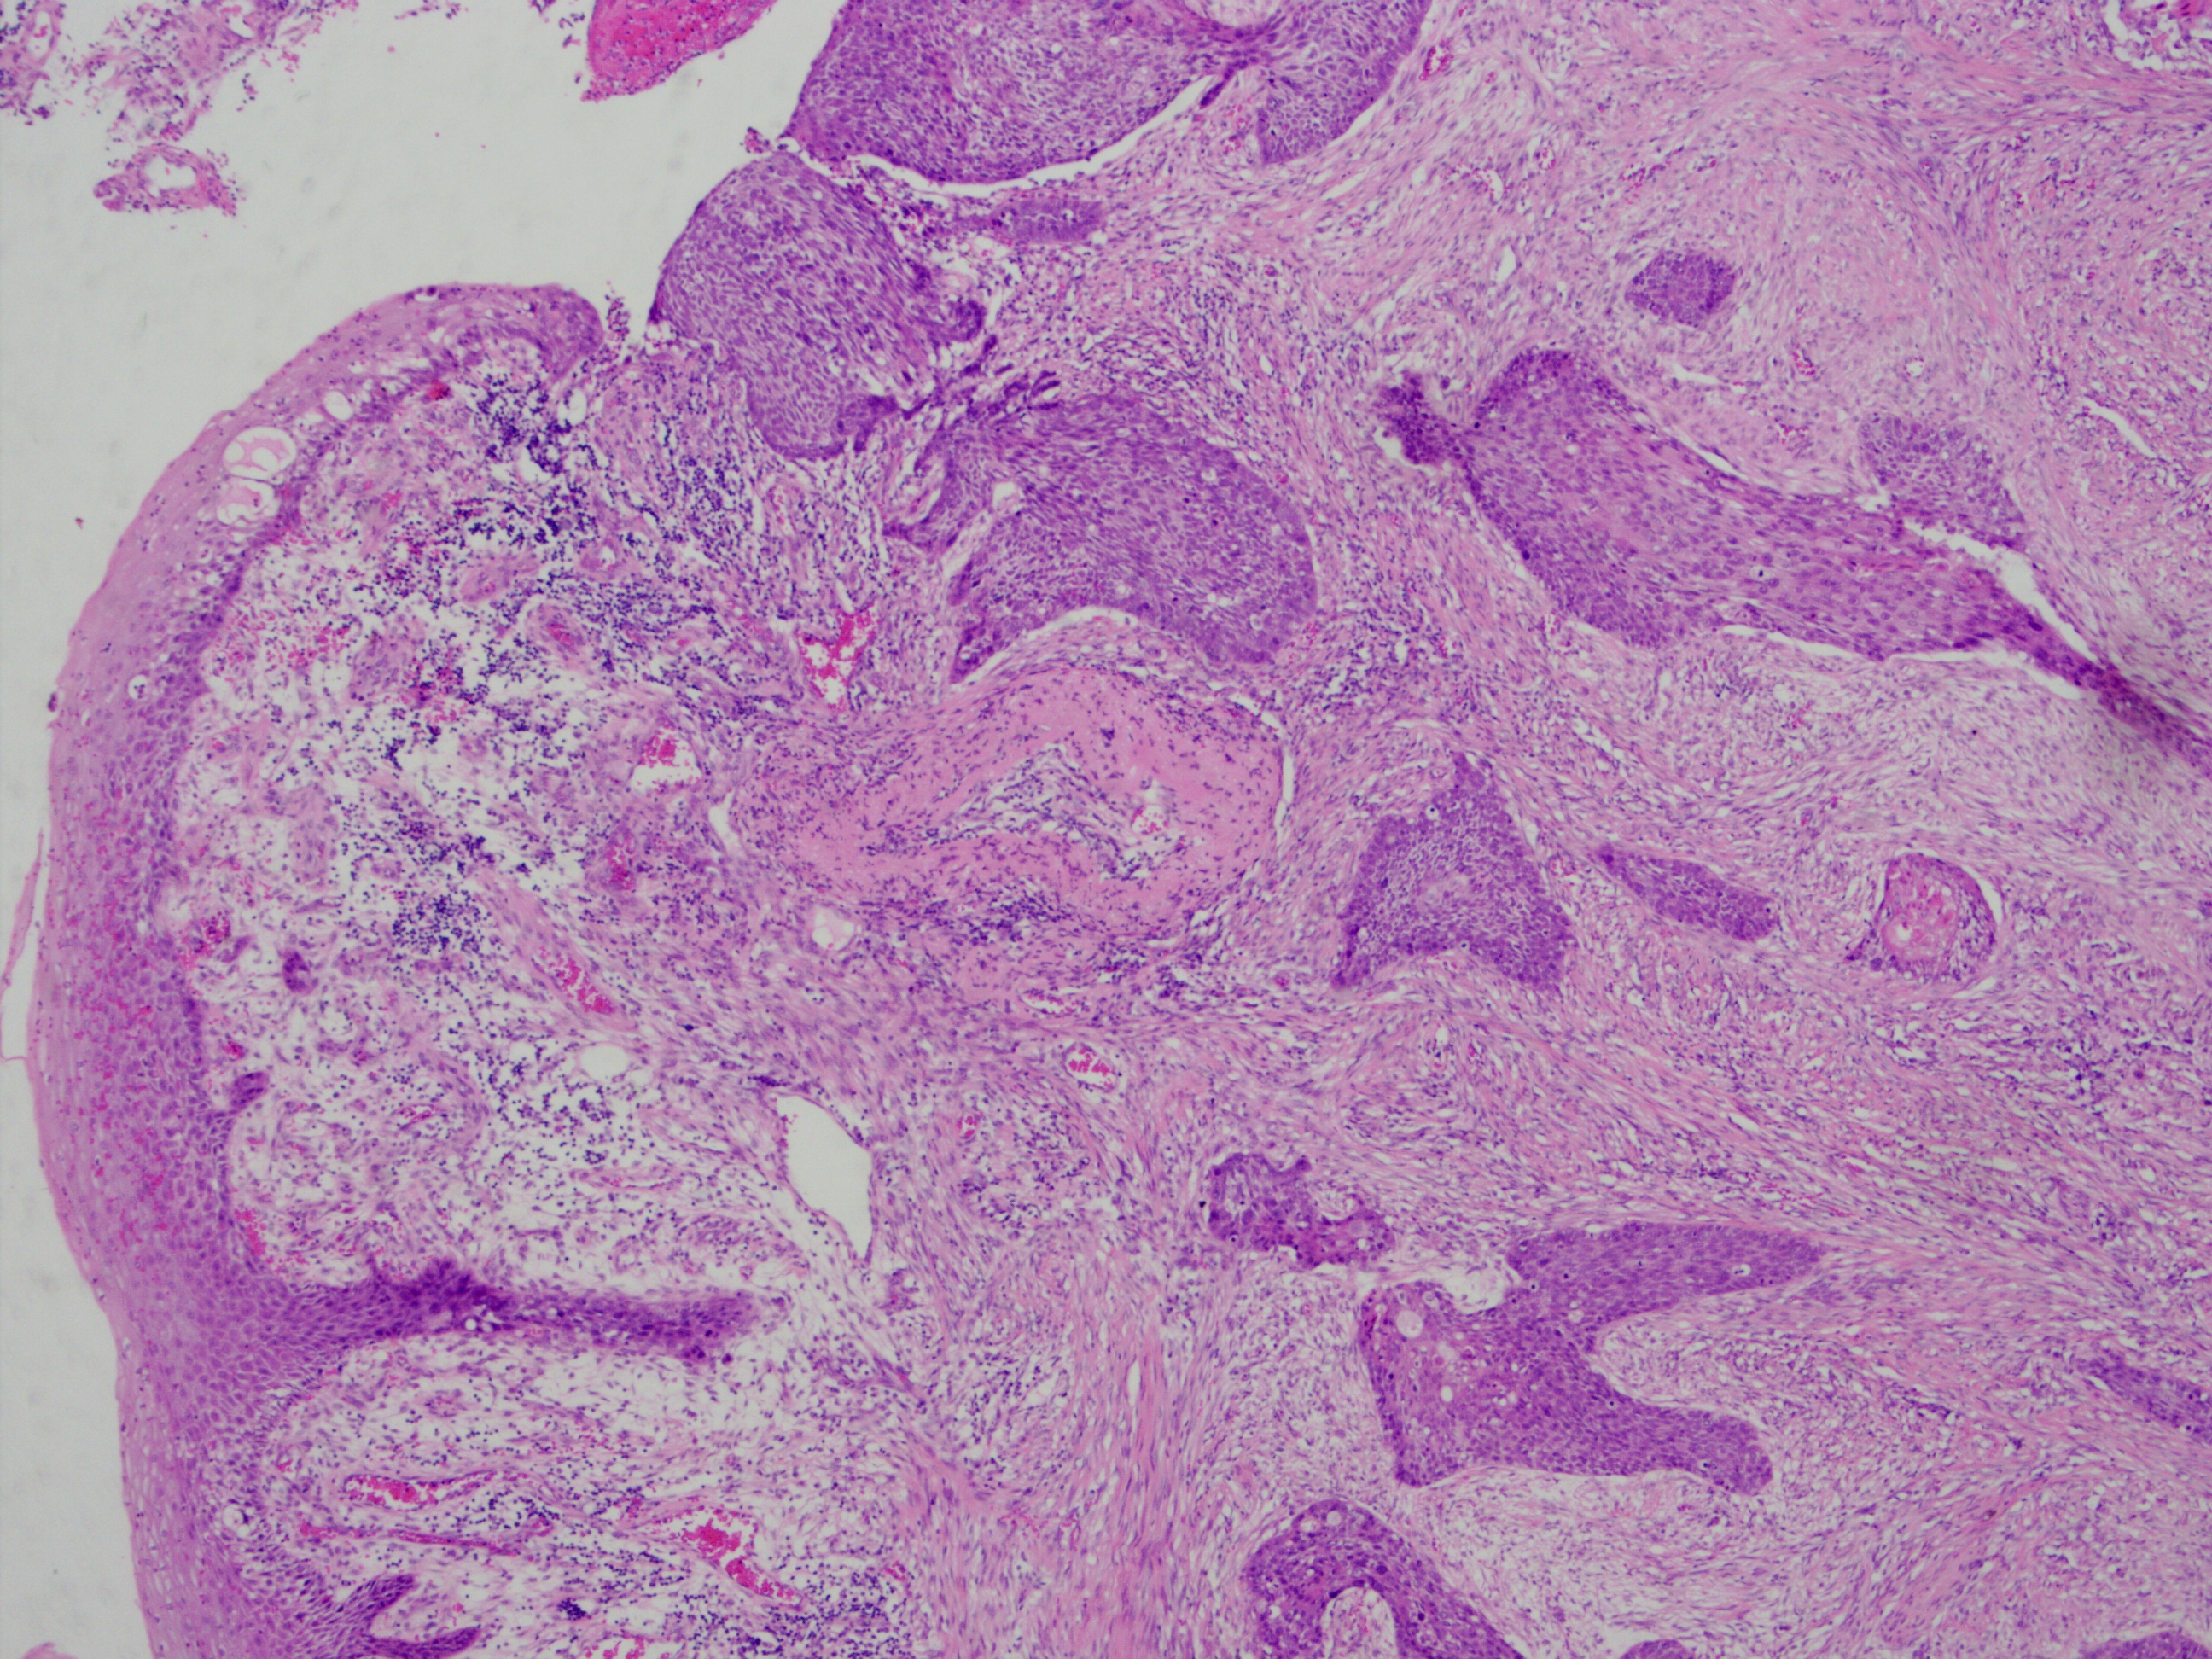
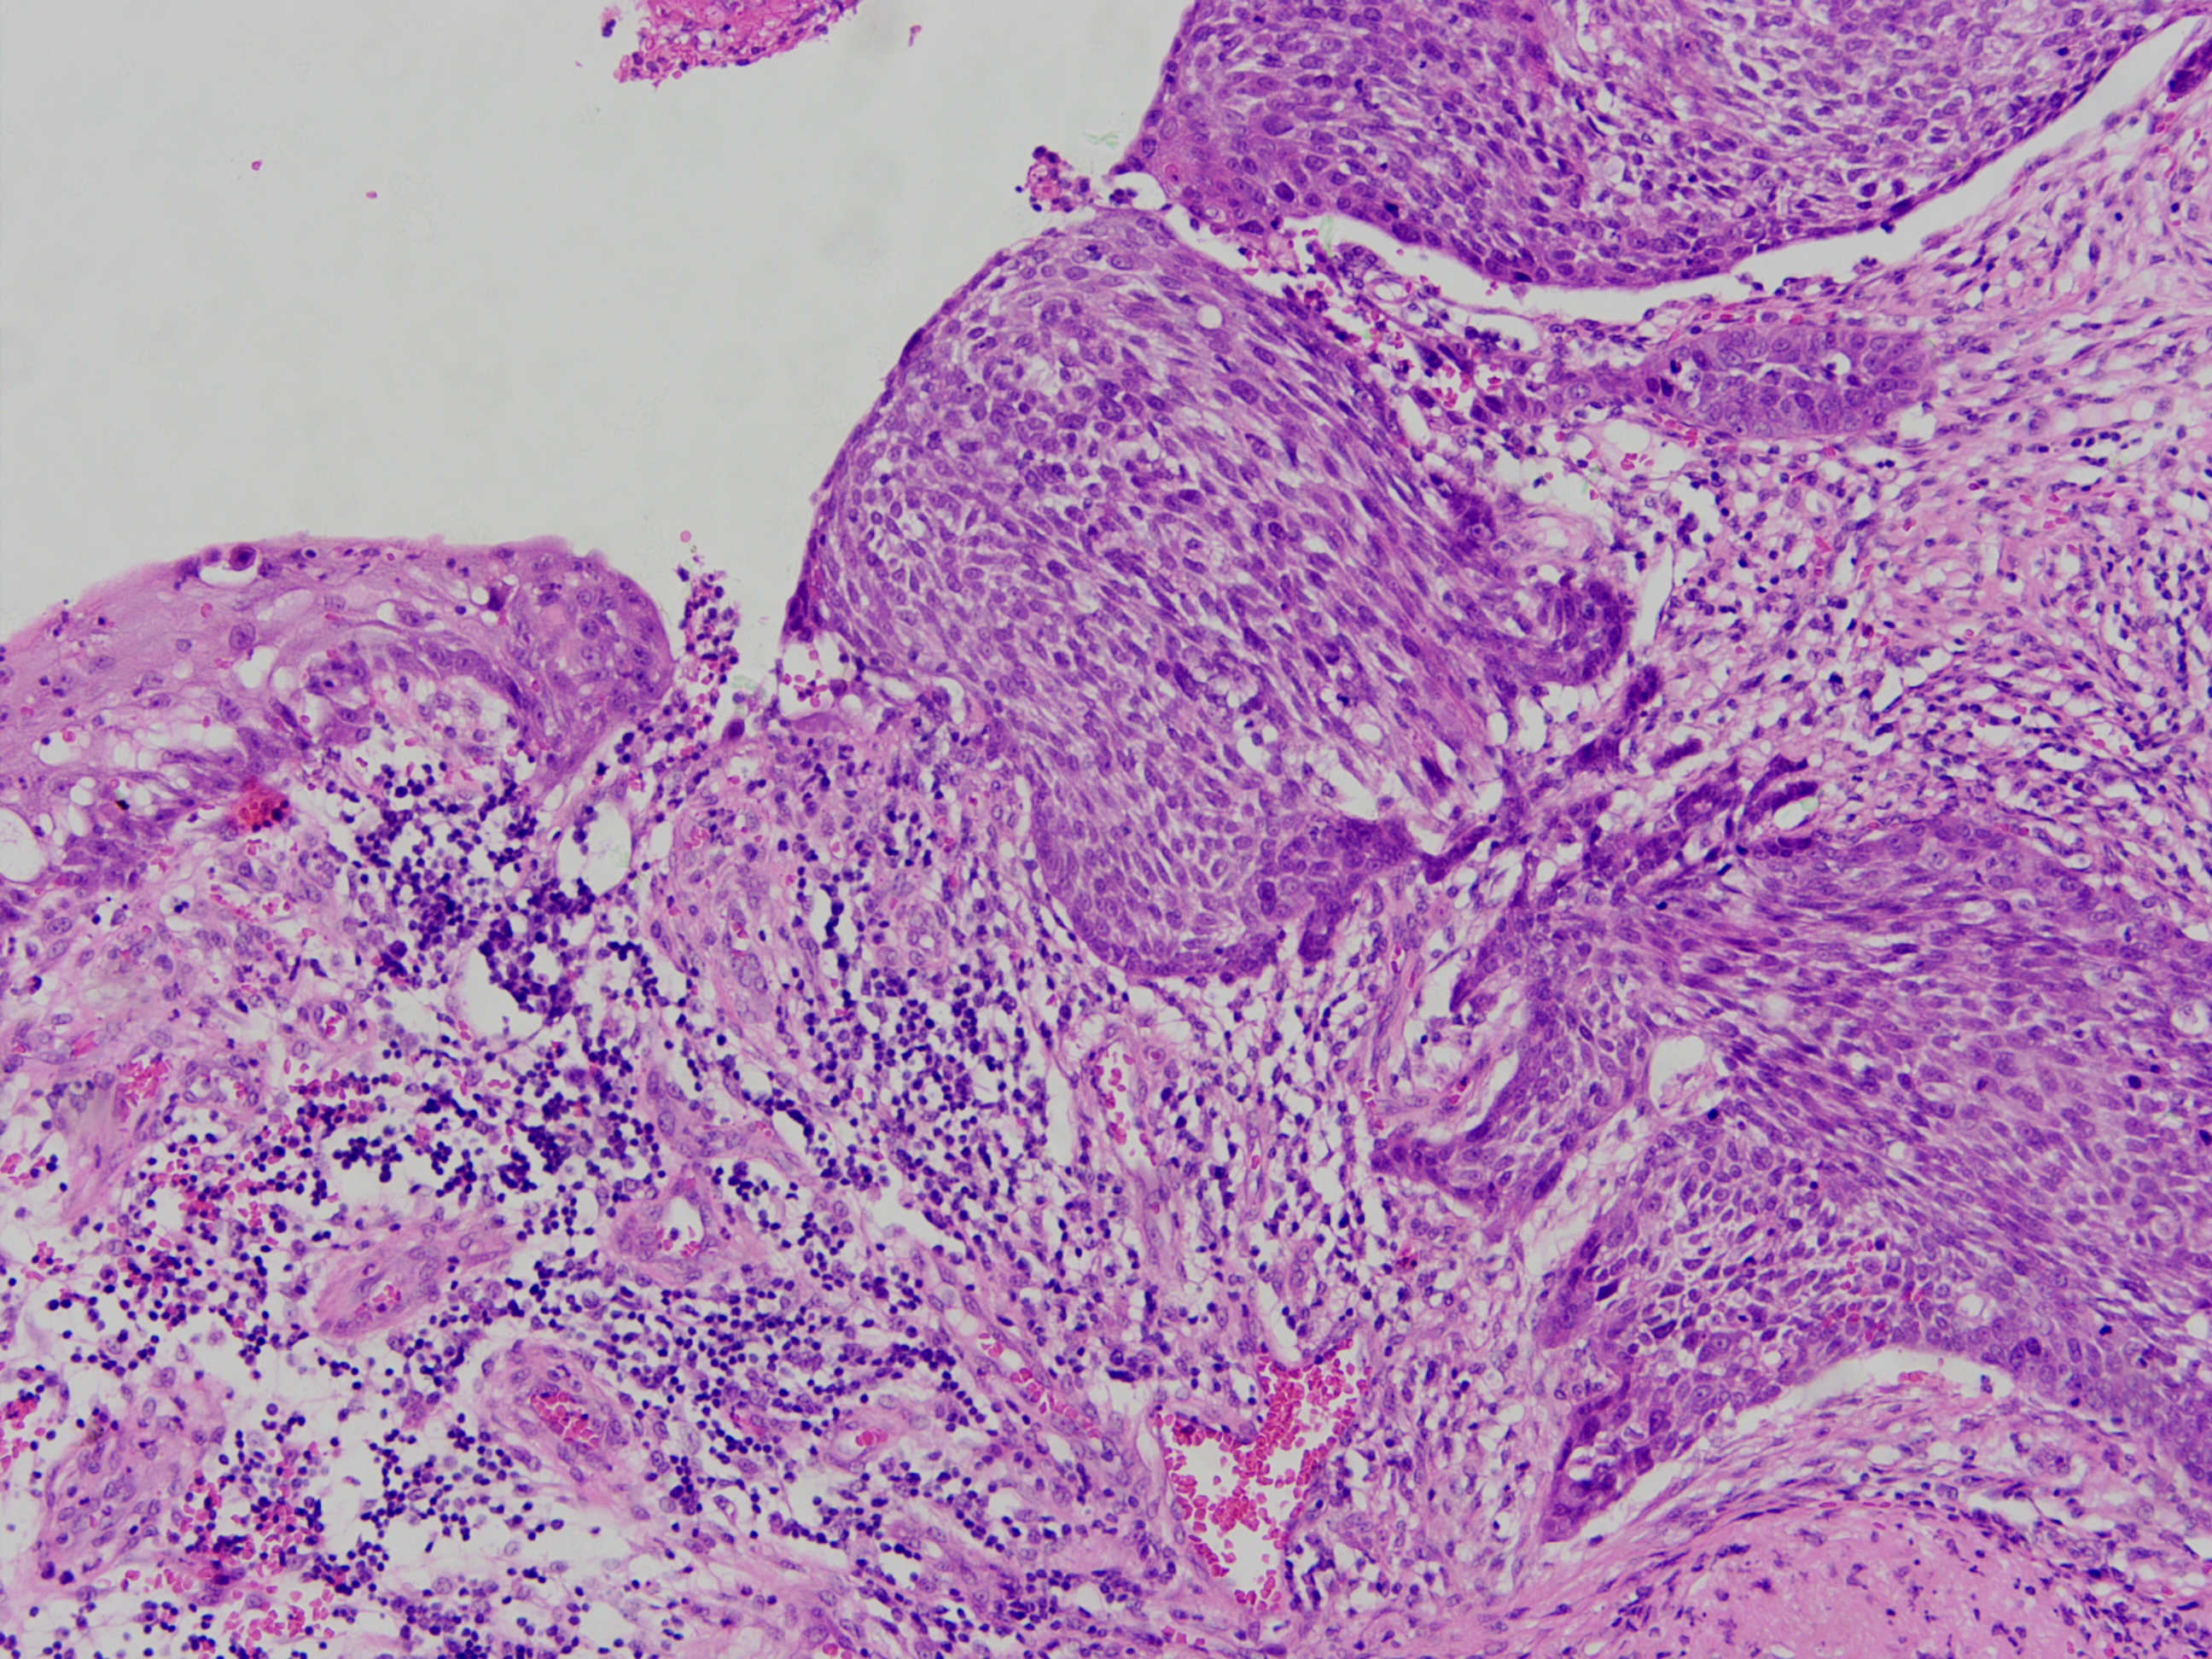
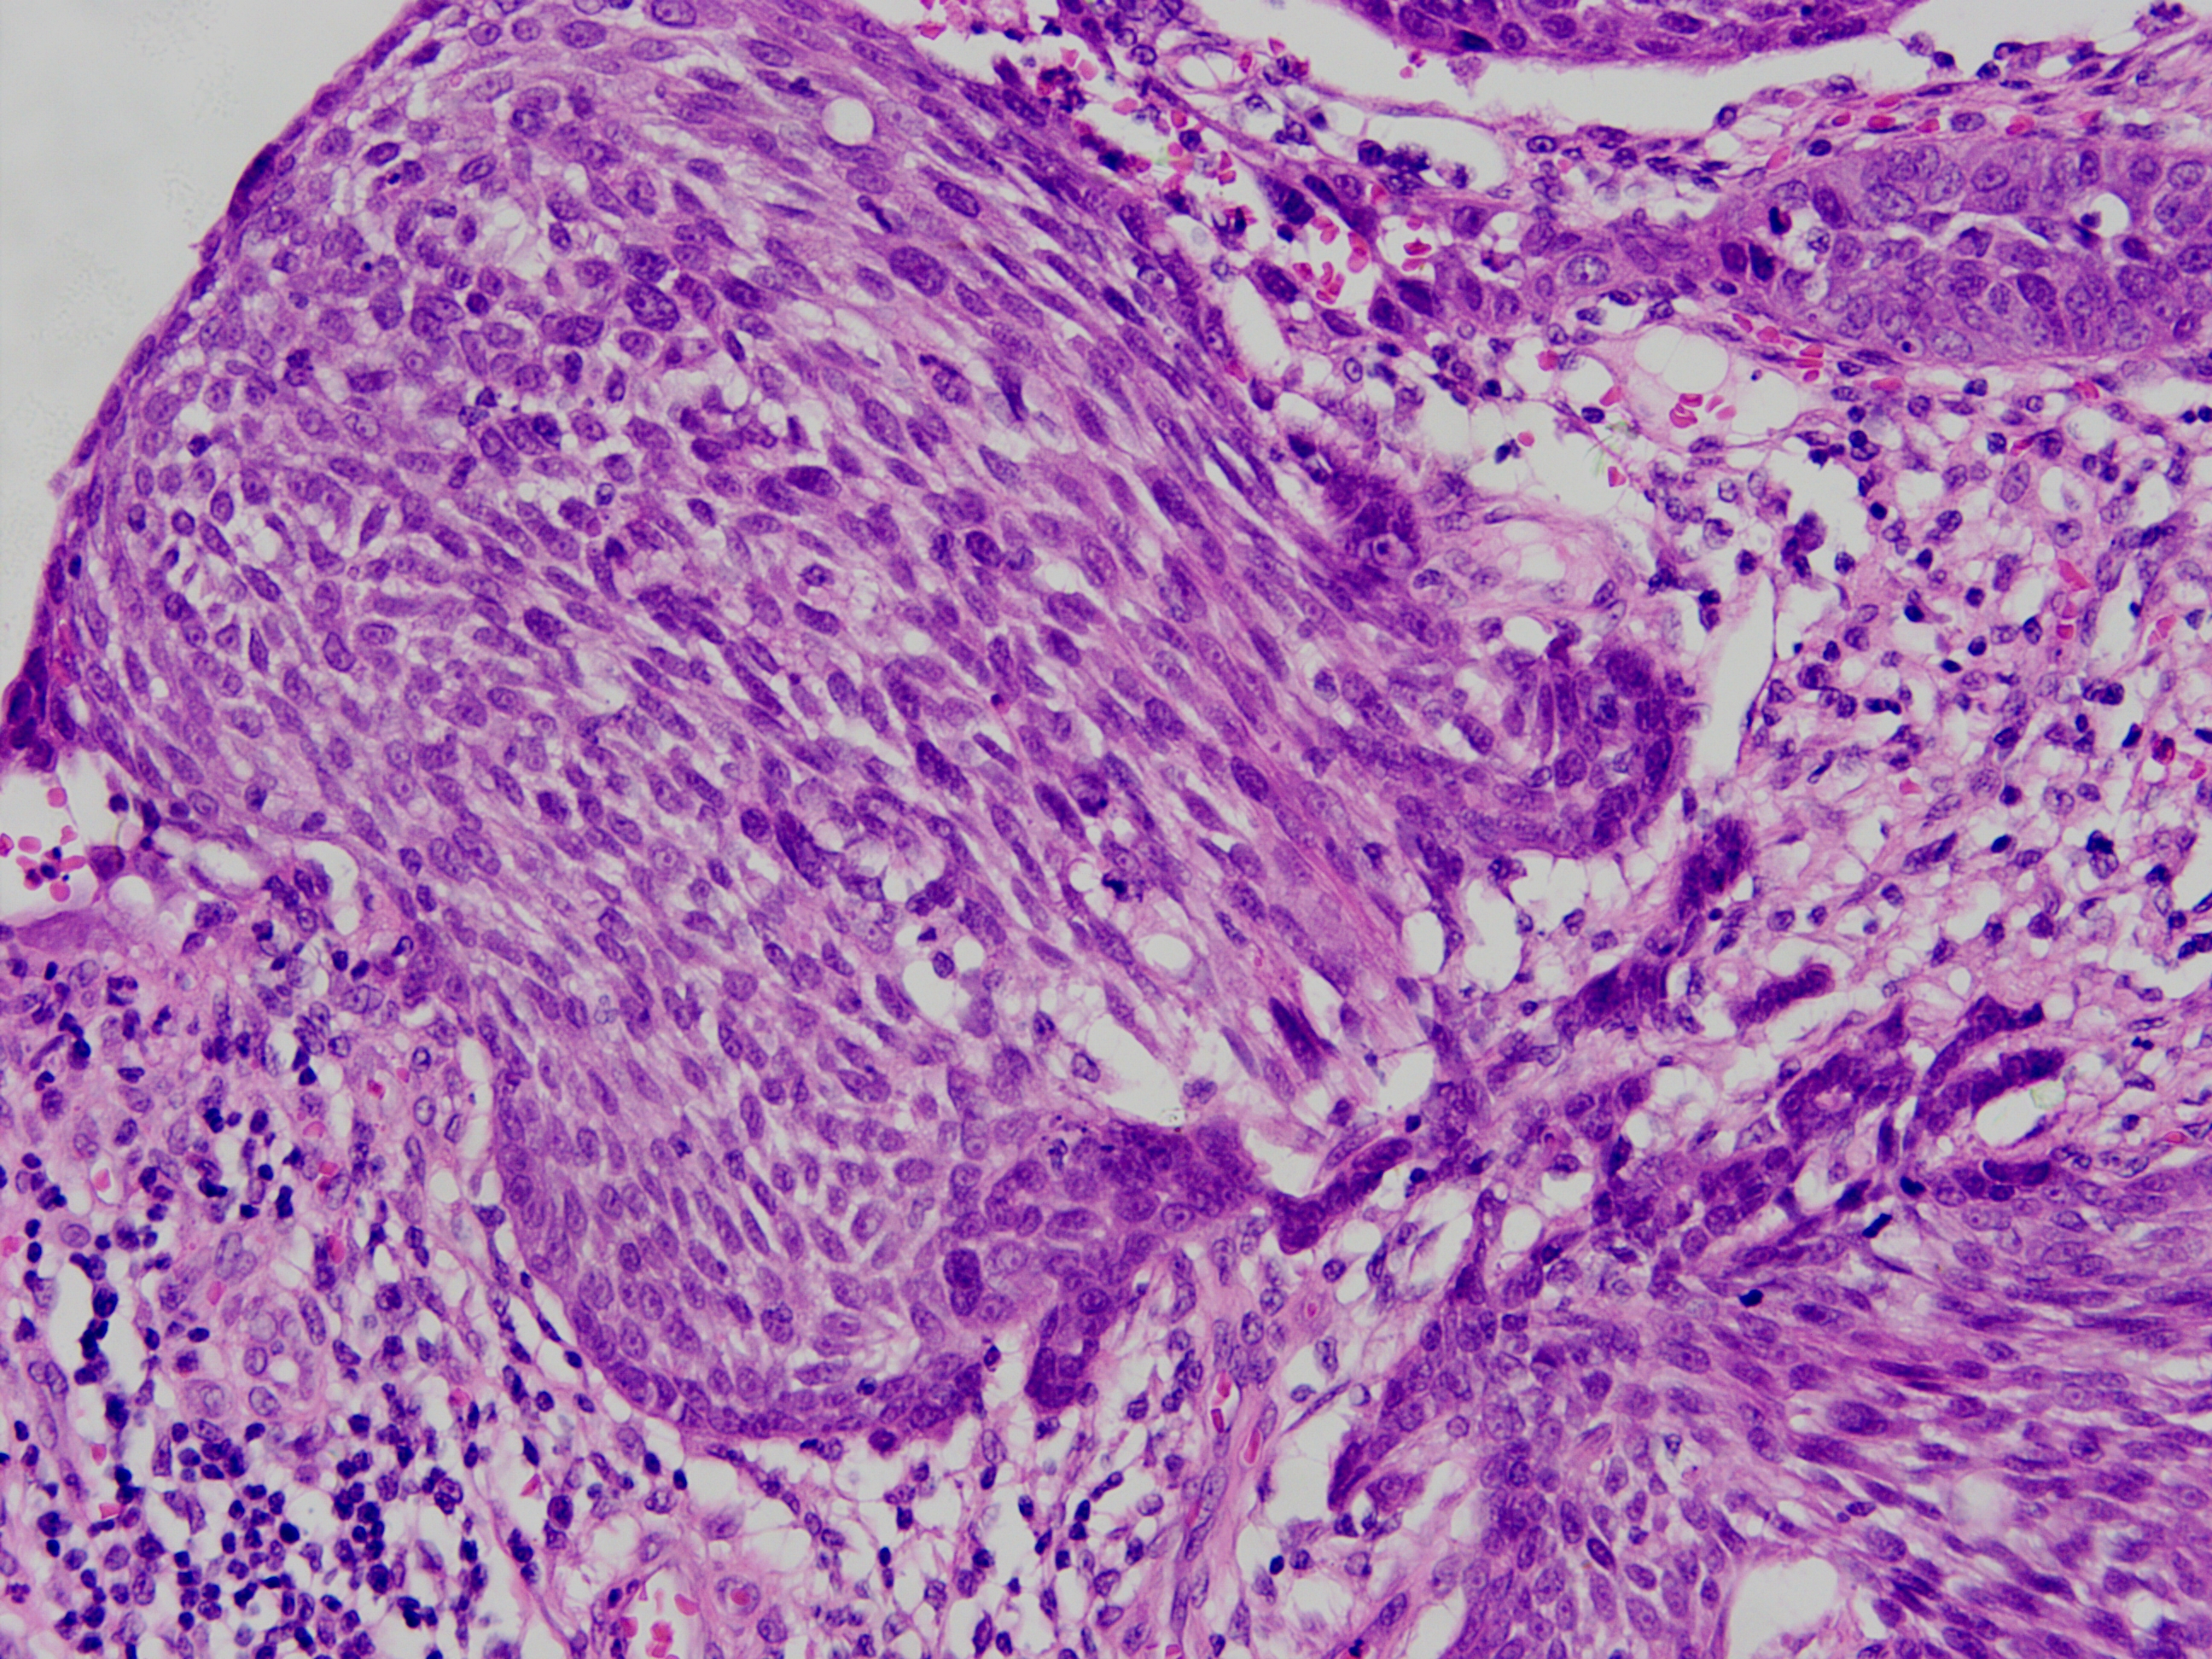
Histology of a lesion of the tongue (H&E). The pathologist photographed the lesion at total magnifications of 40×, 100× and 200×, in that order.
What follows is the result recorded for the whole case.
The tumor was diagnosed as poorly differentiated squamous cell carcinoma of the tongue.